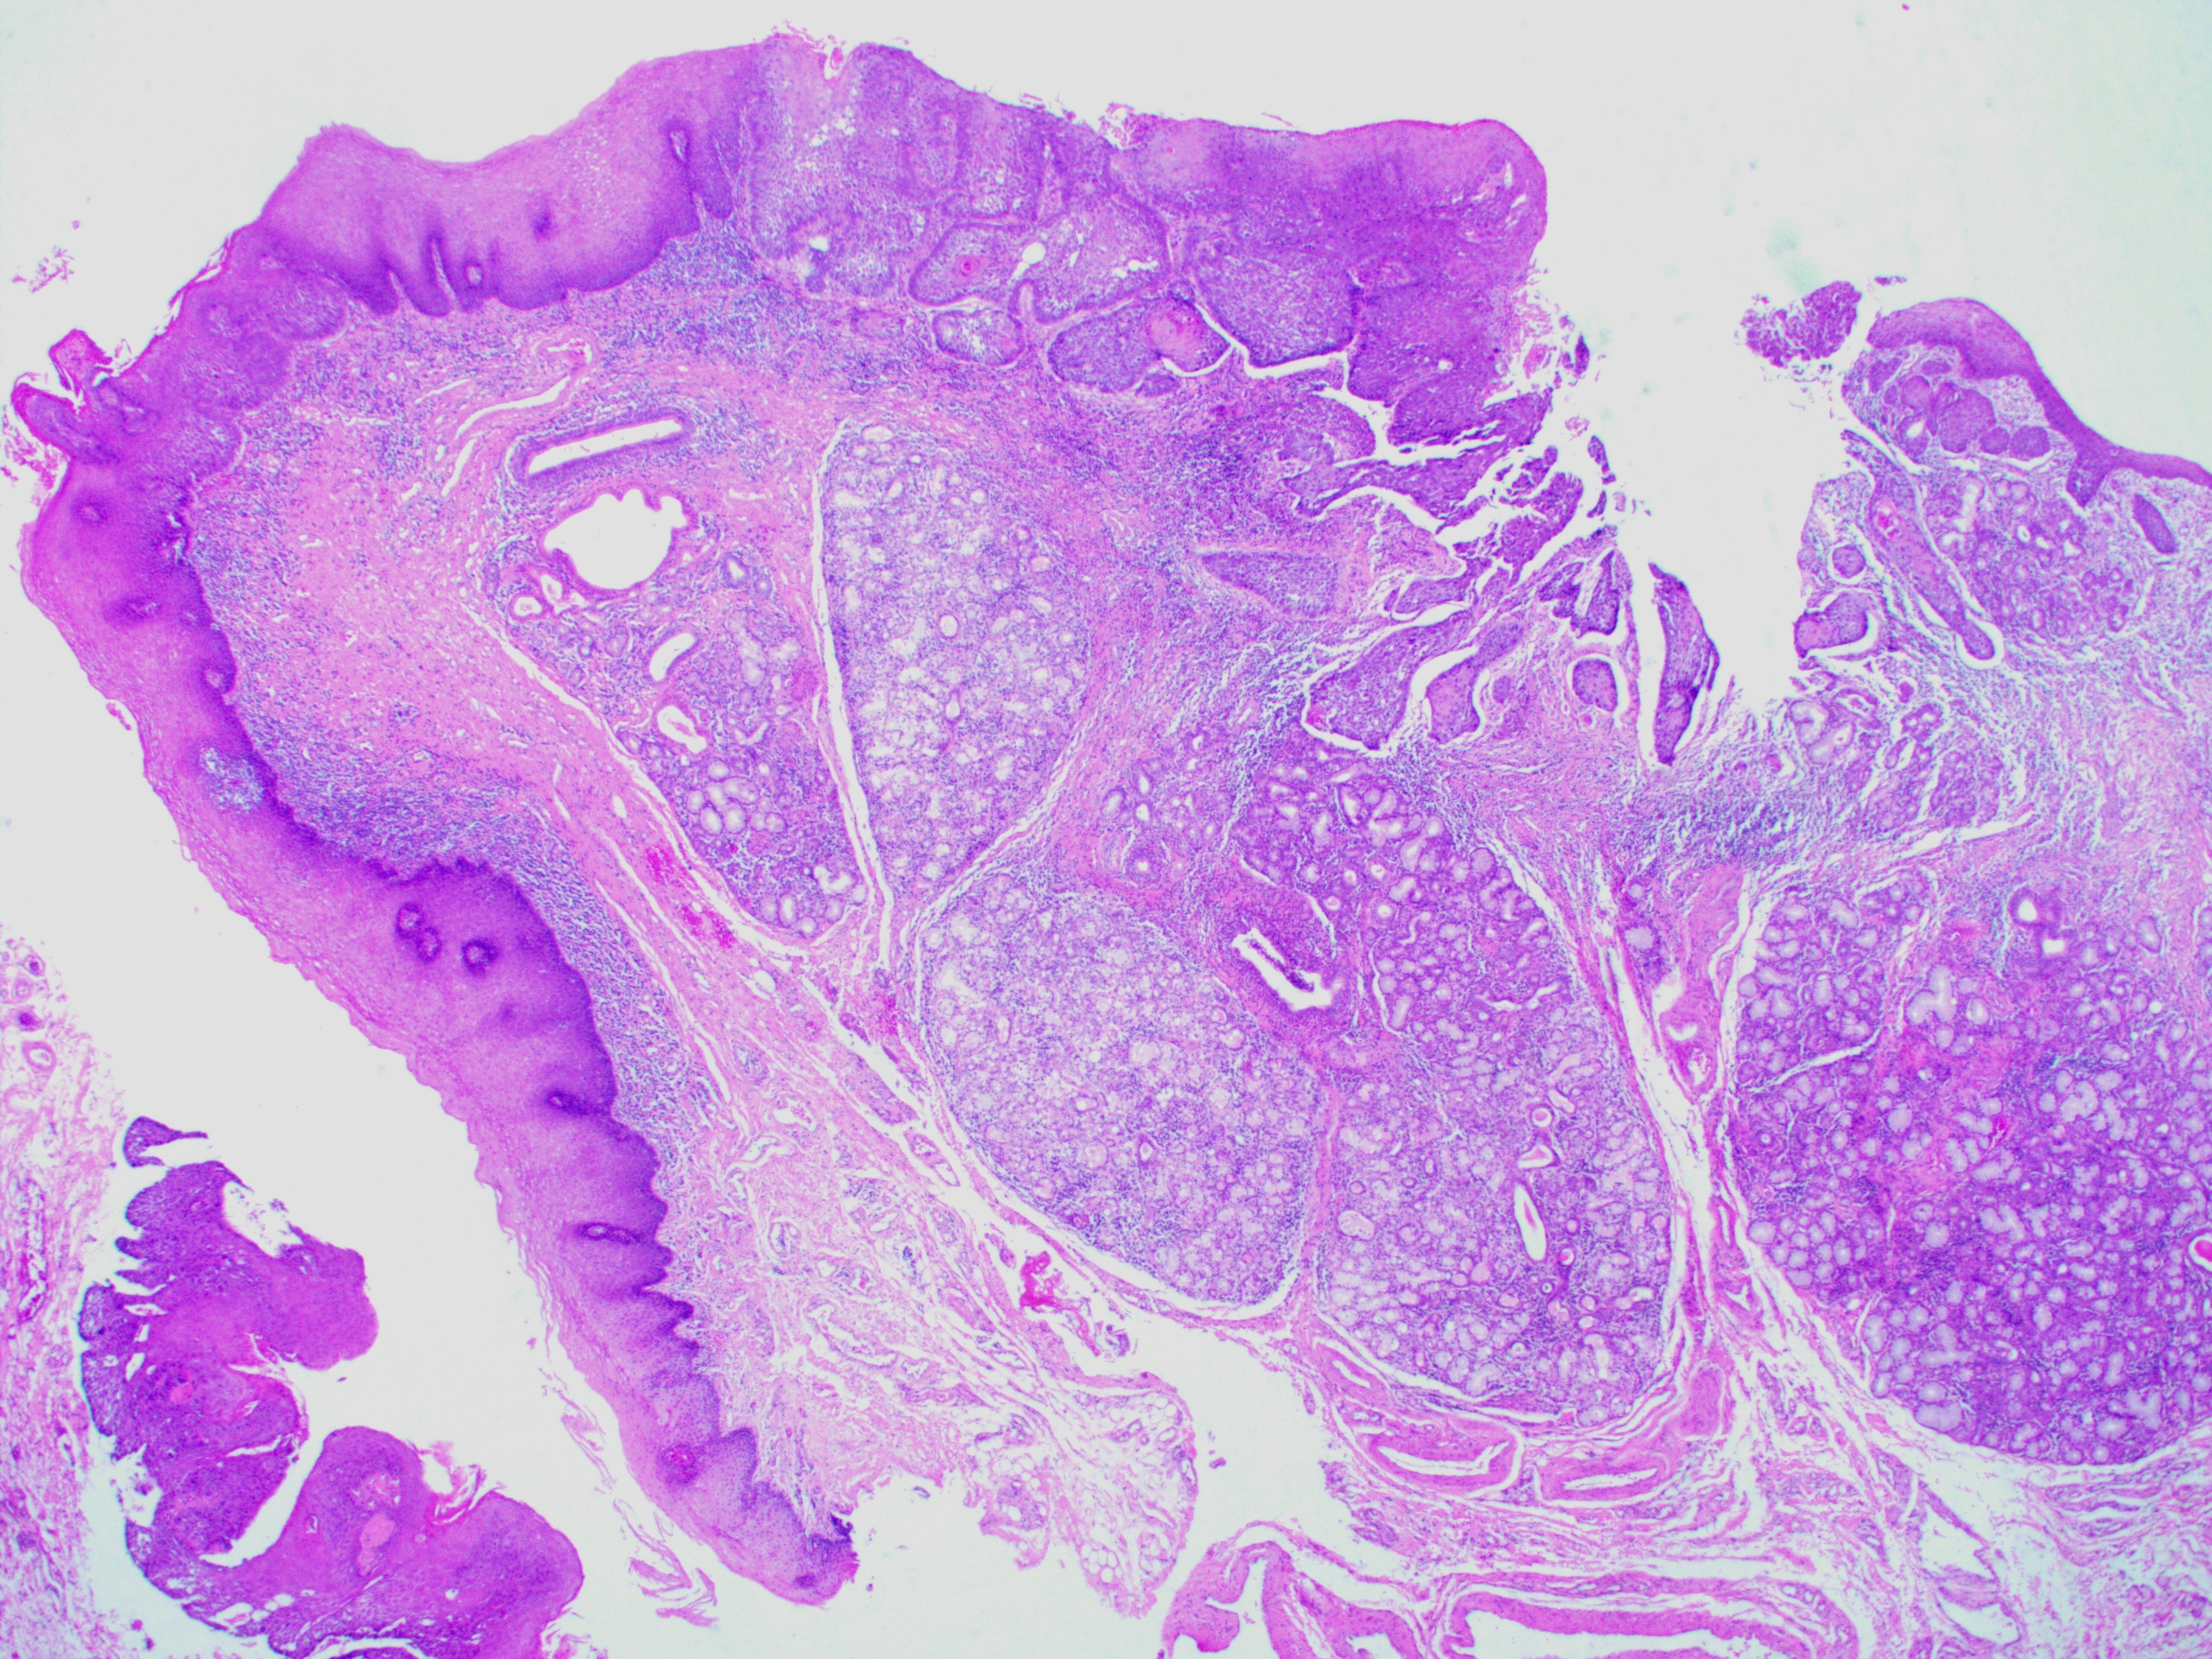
Figure 1. H&E, 2x objective.
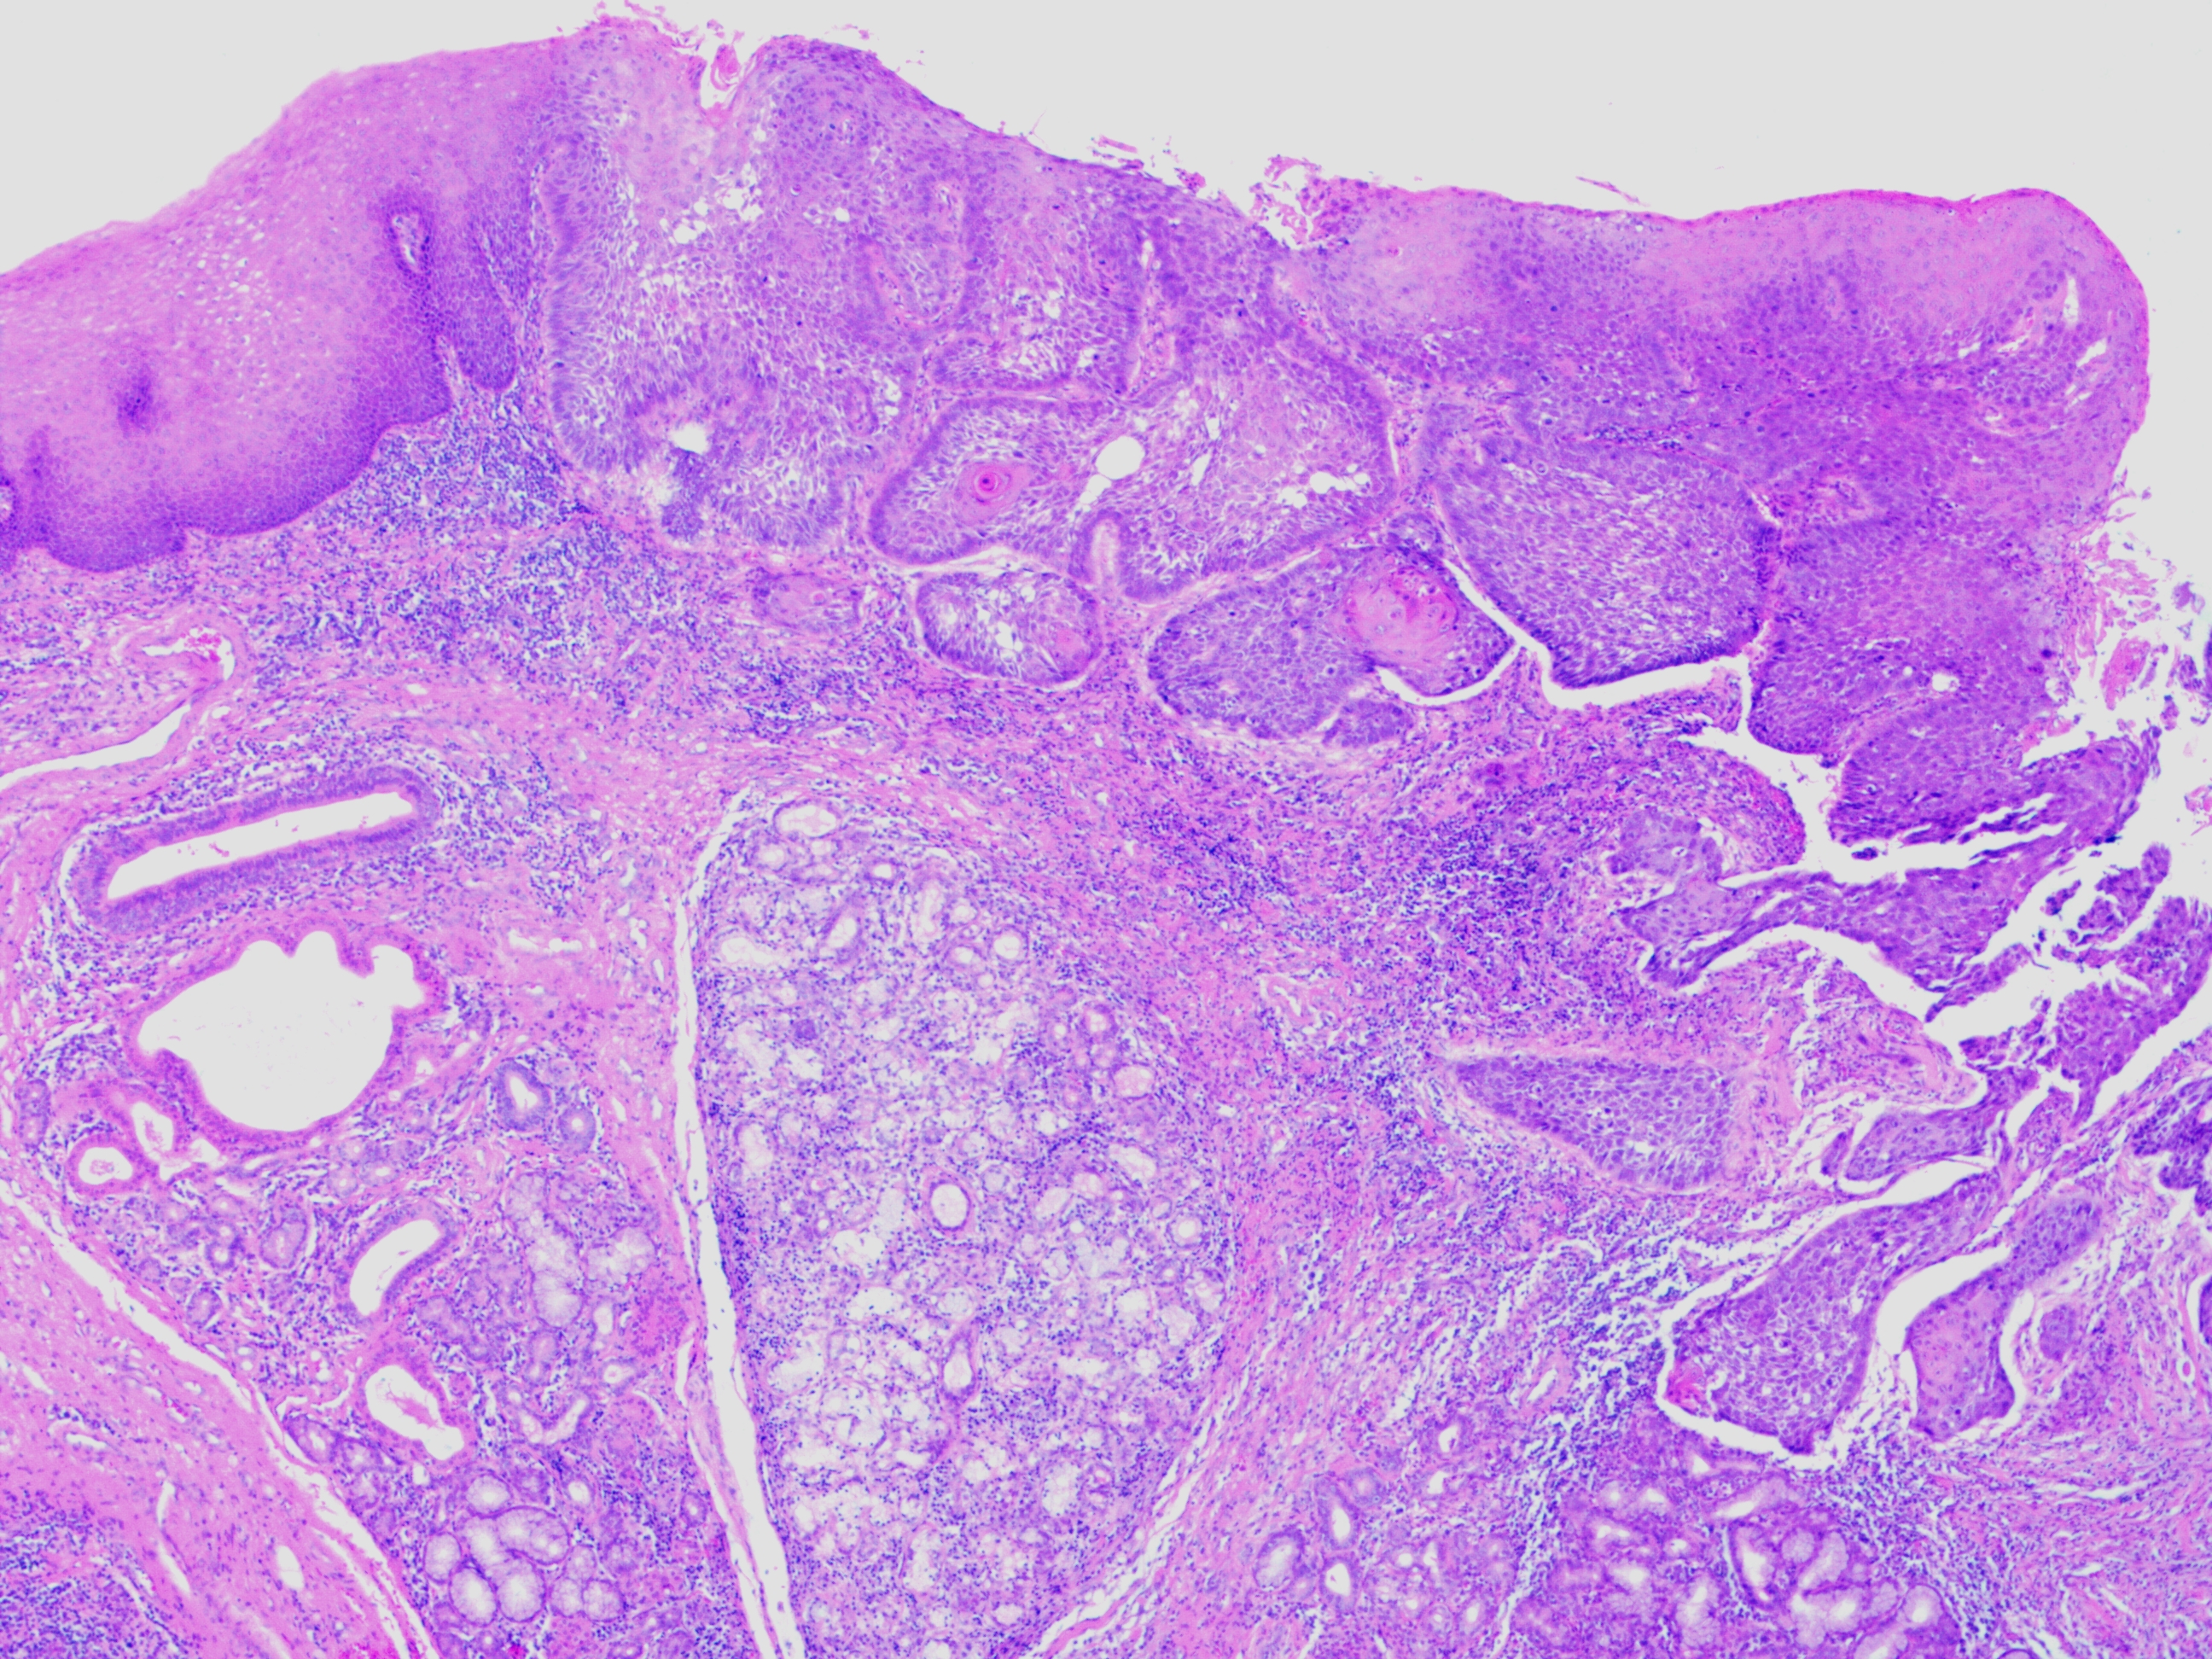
Figure 2. H&E, 4x objective.
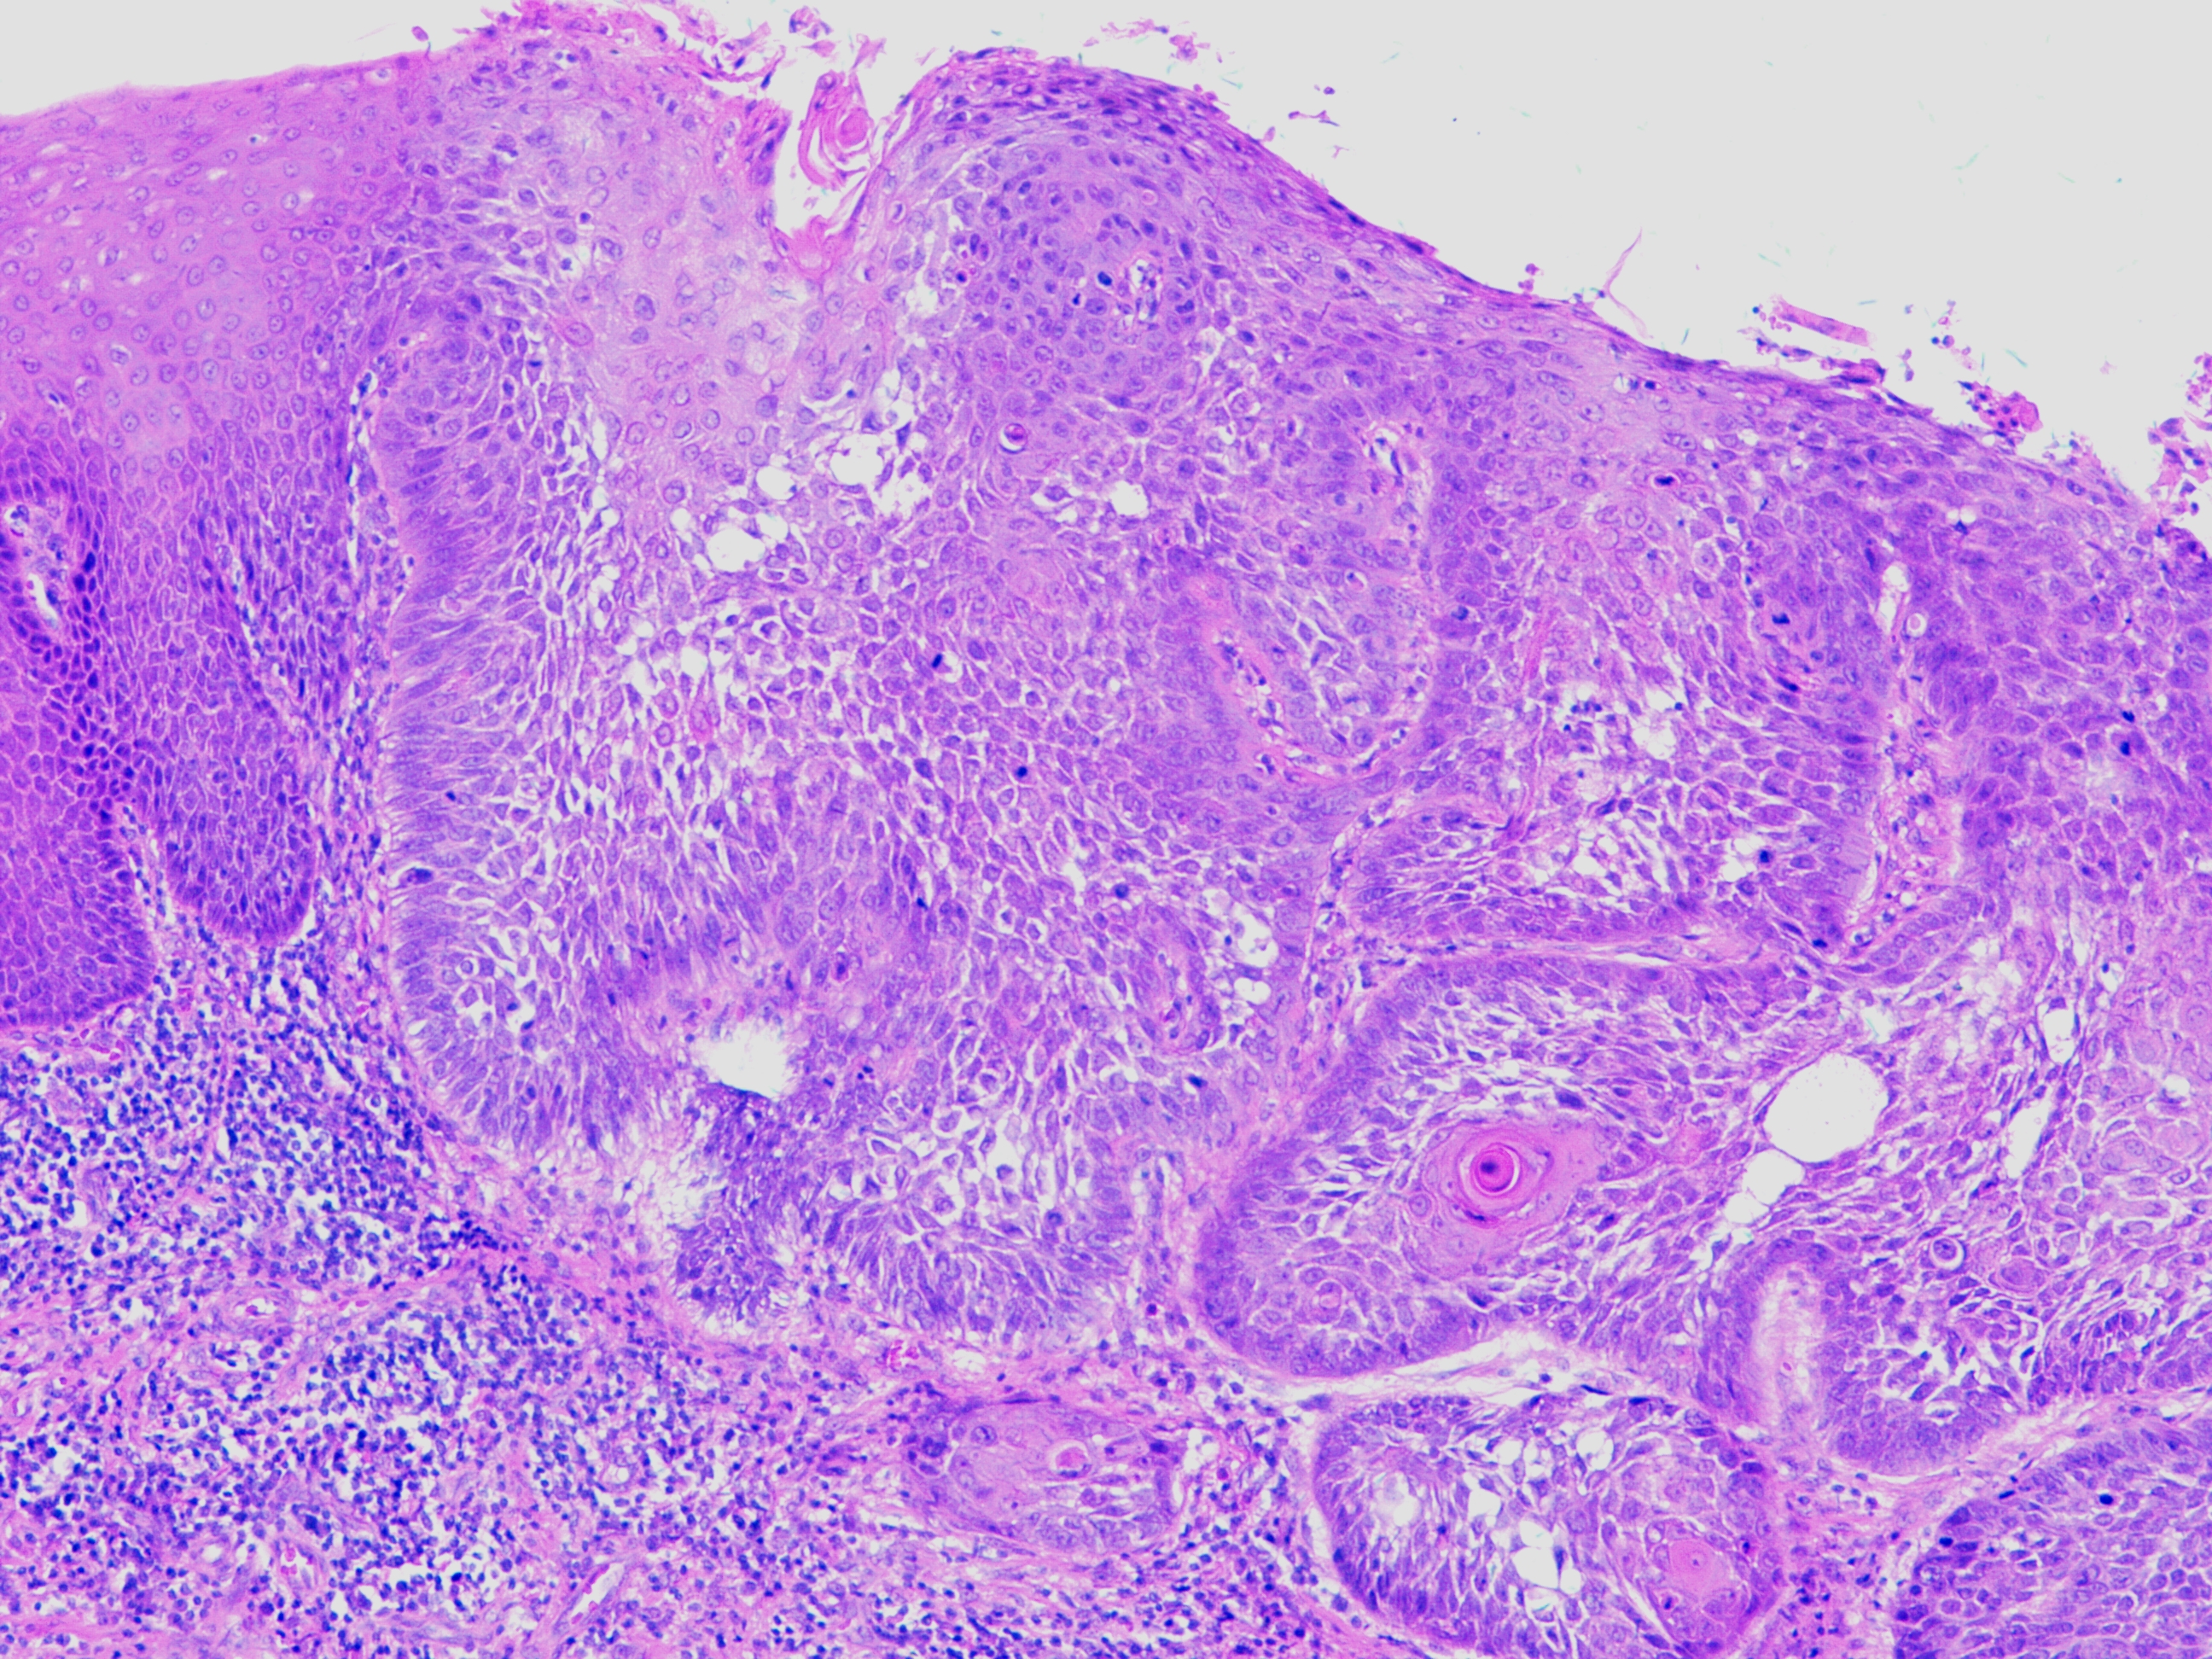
Figure 3. H&E, 10x objective.
Hematoxylin and eosin section from the floor of the mouth, with the tumor photographed through the microscope.
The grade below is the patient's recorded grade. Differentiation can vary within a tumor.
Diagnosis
Squamous cell carcinoma (SCC), moderately differentiated.